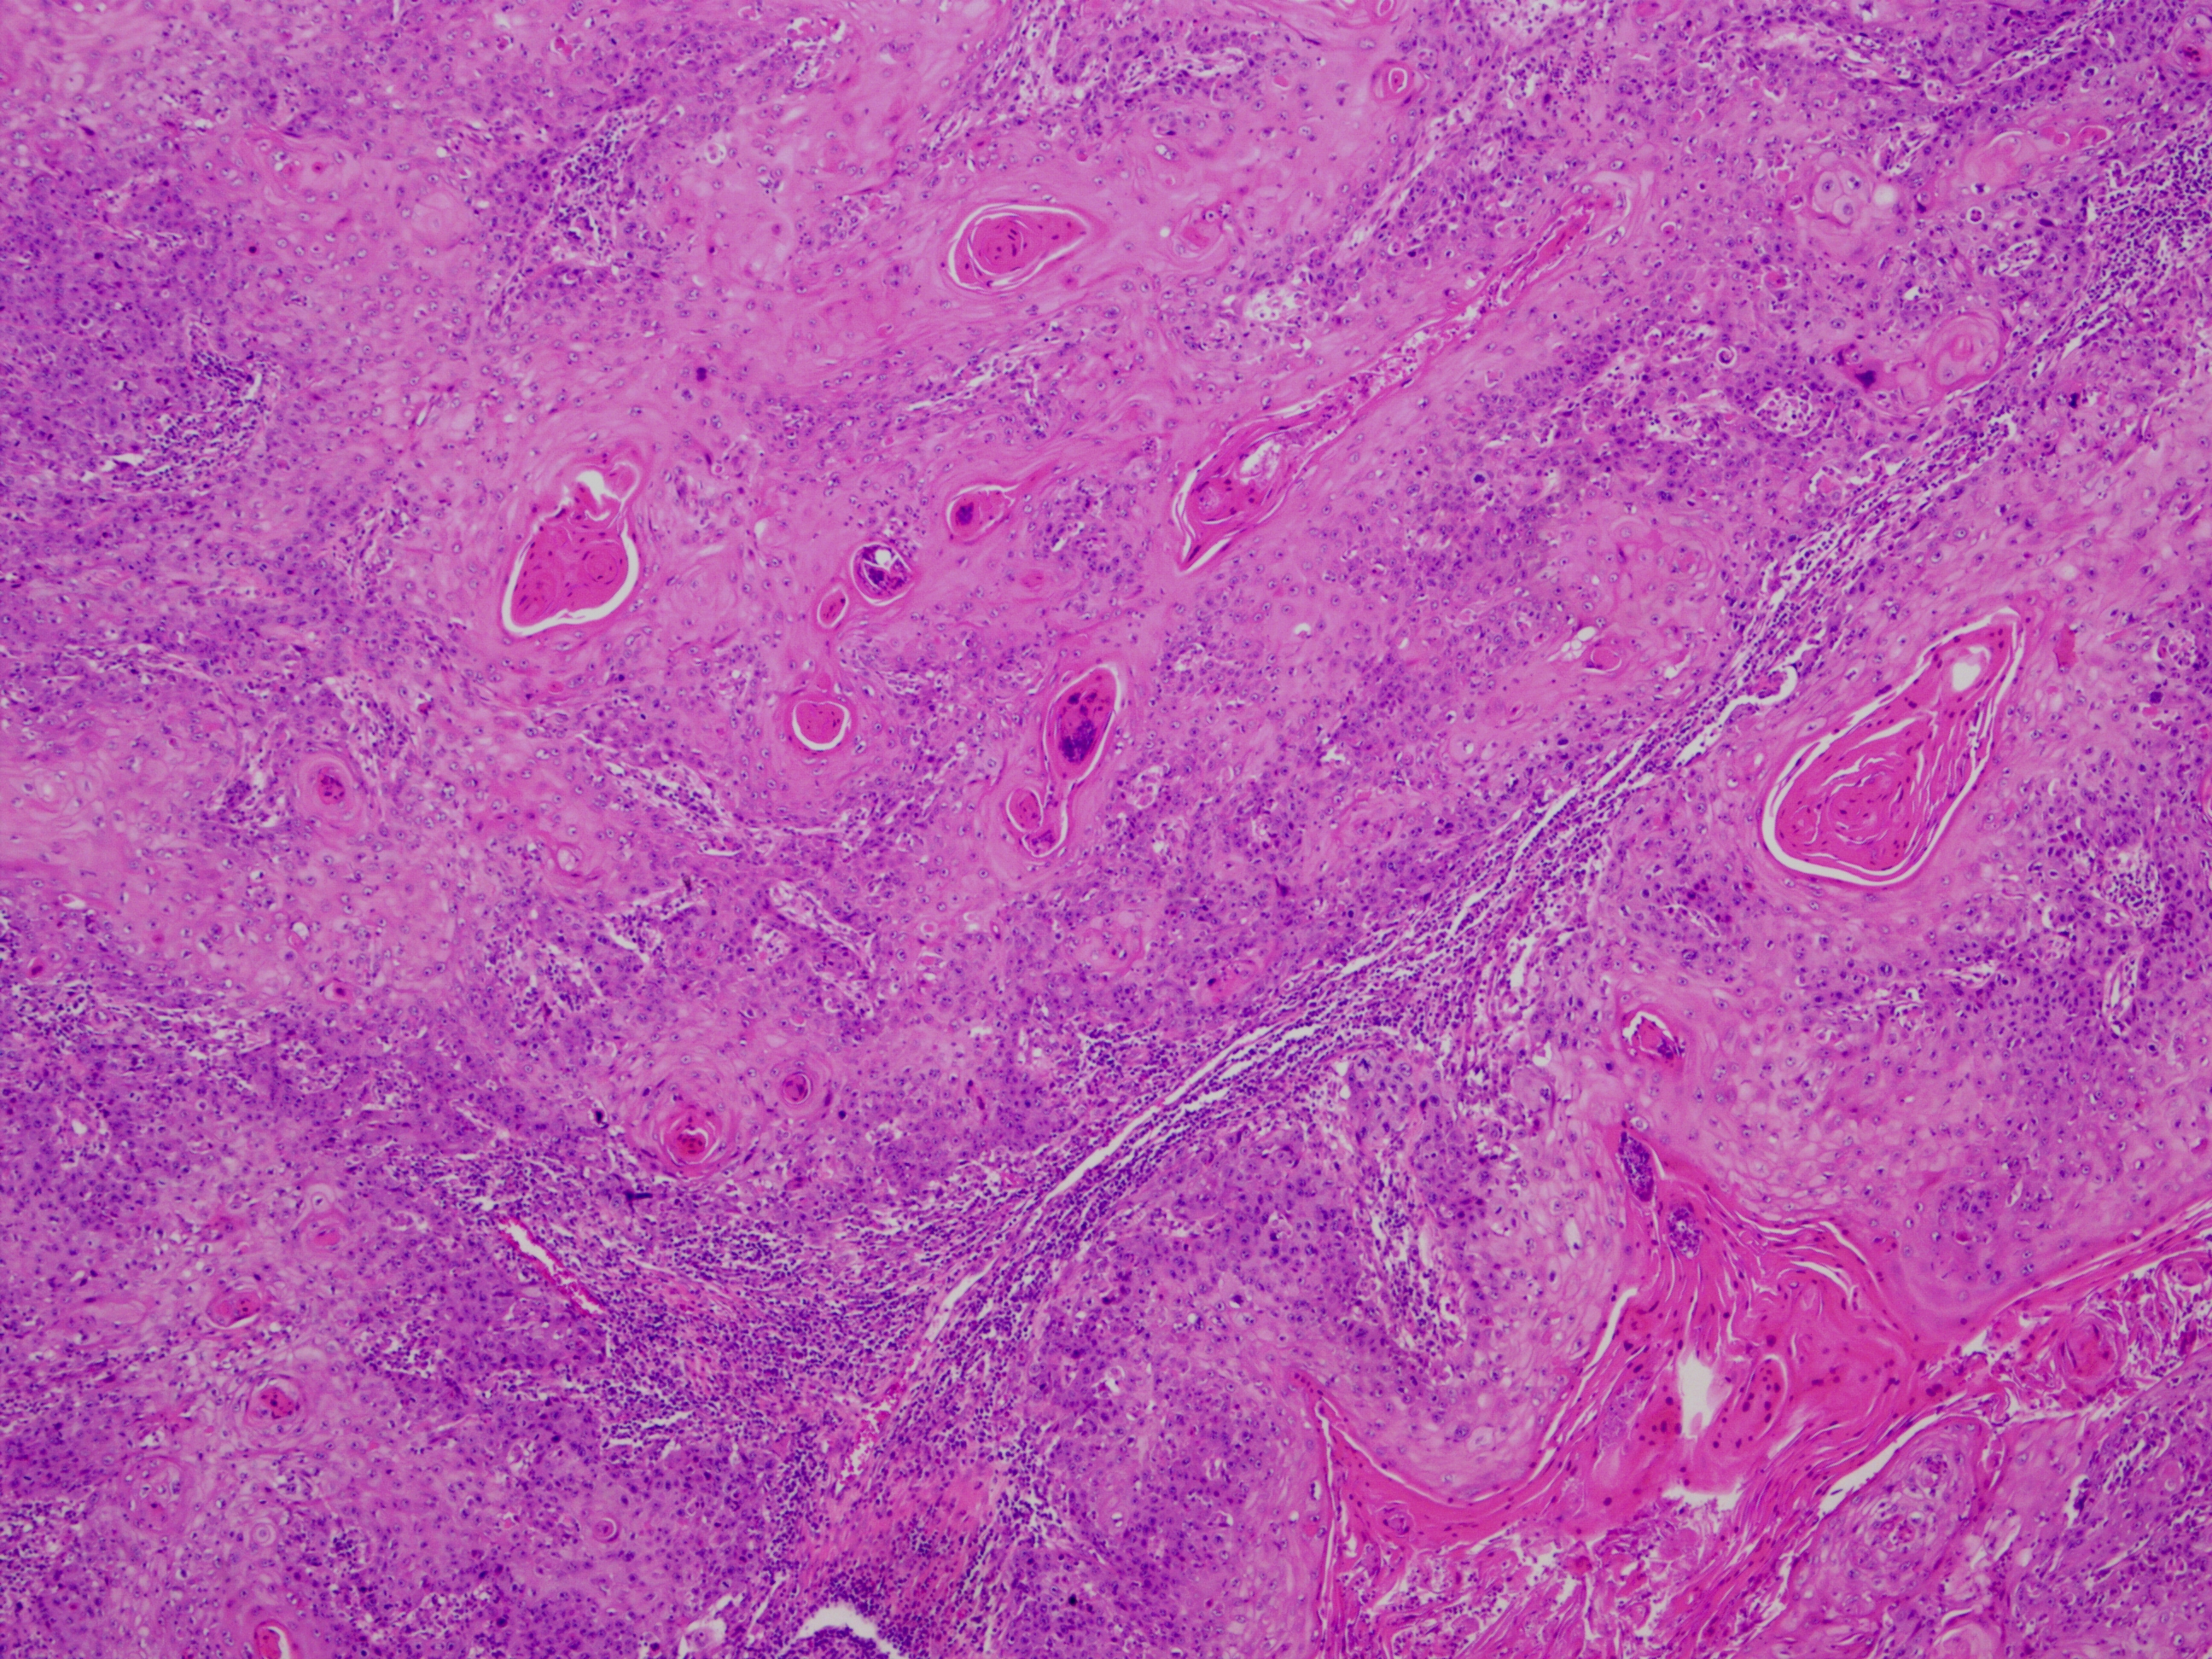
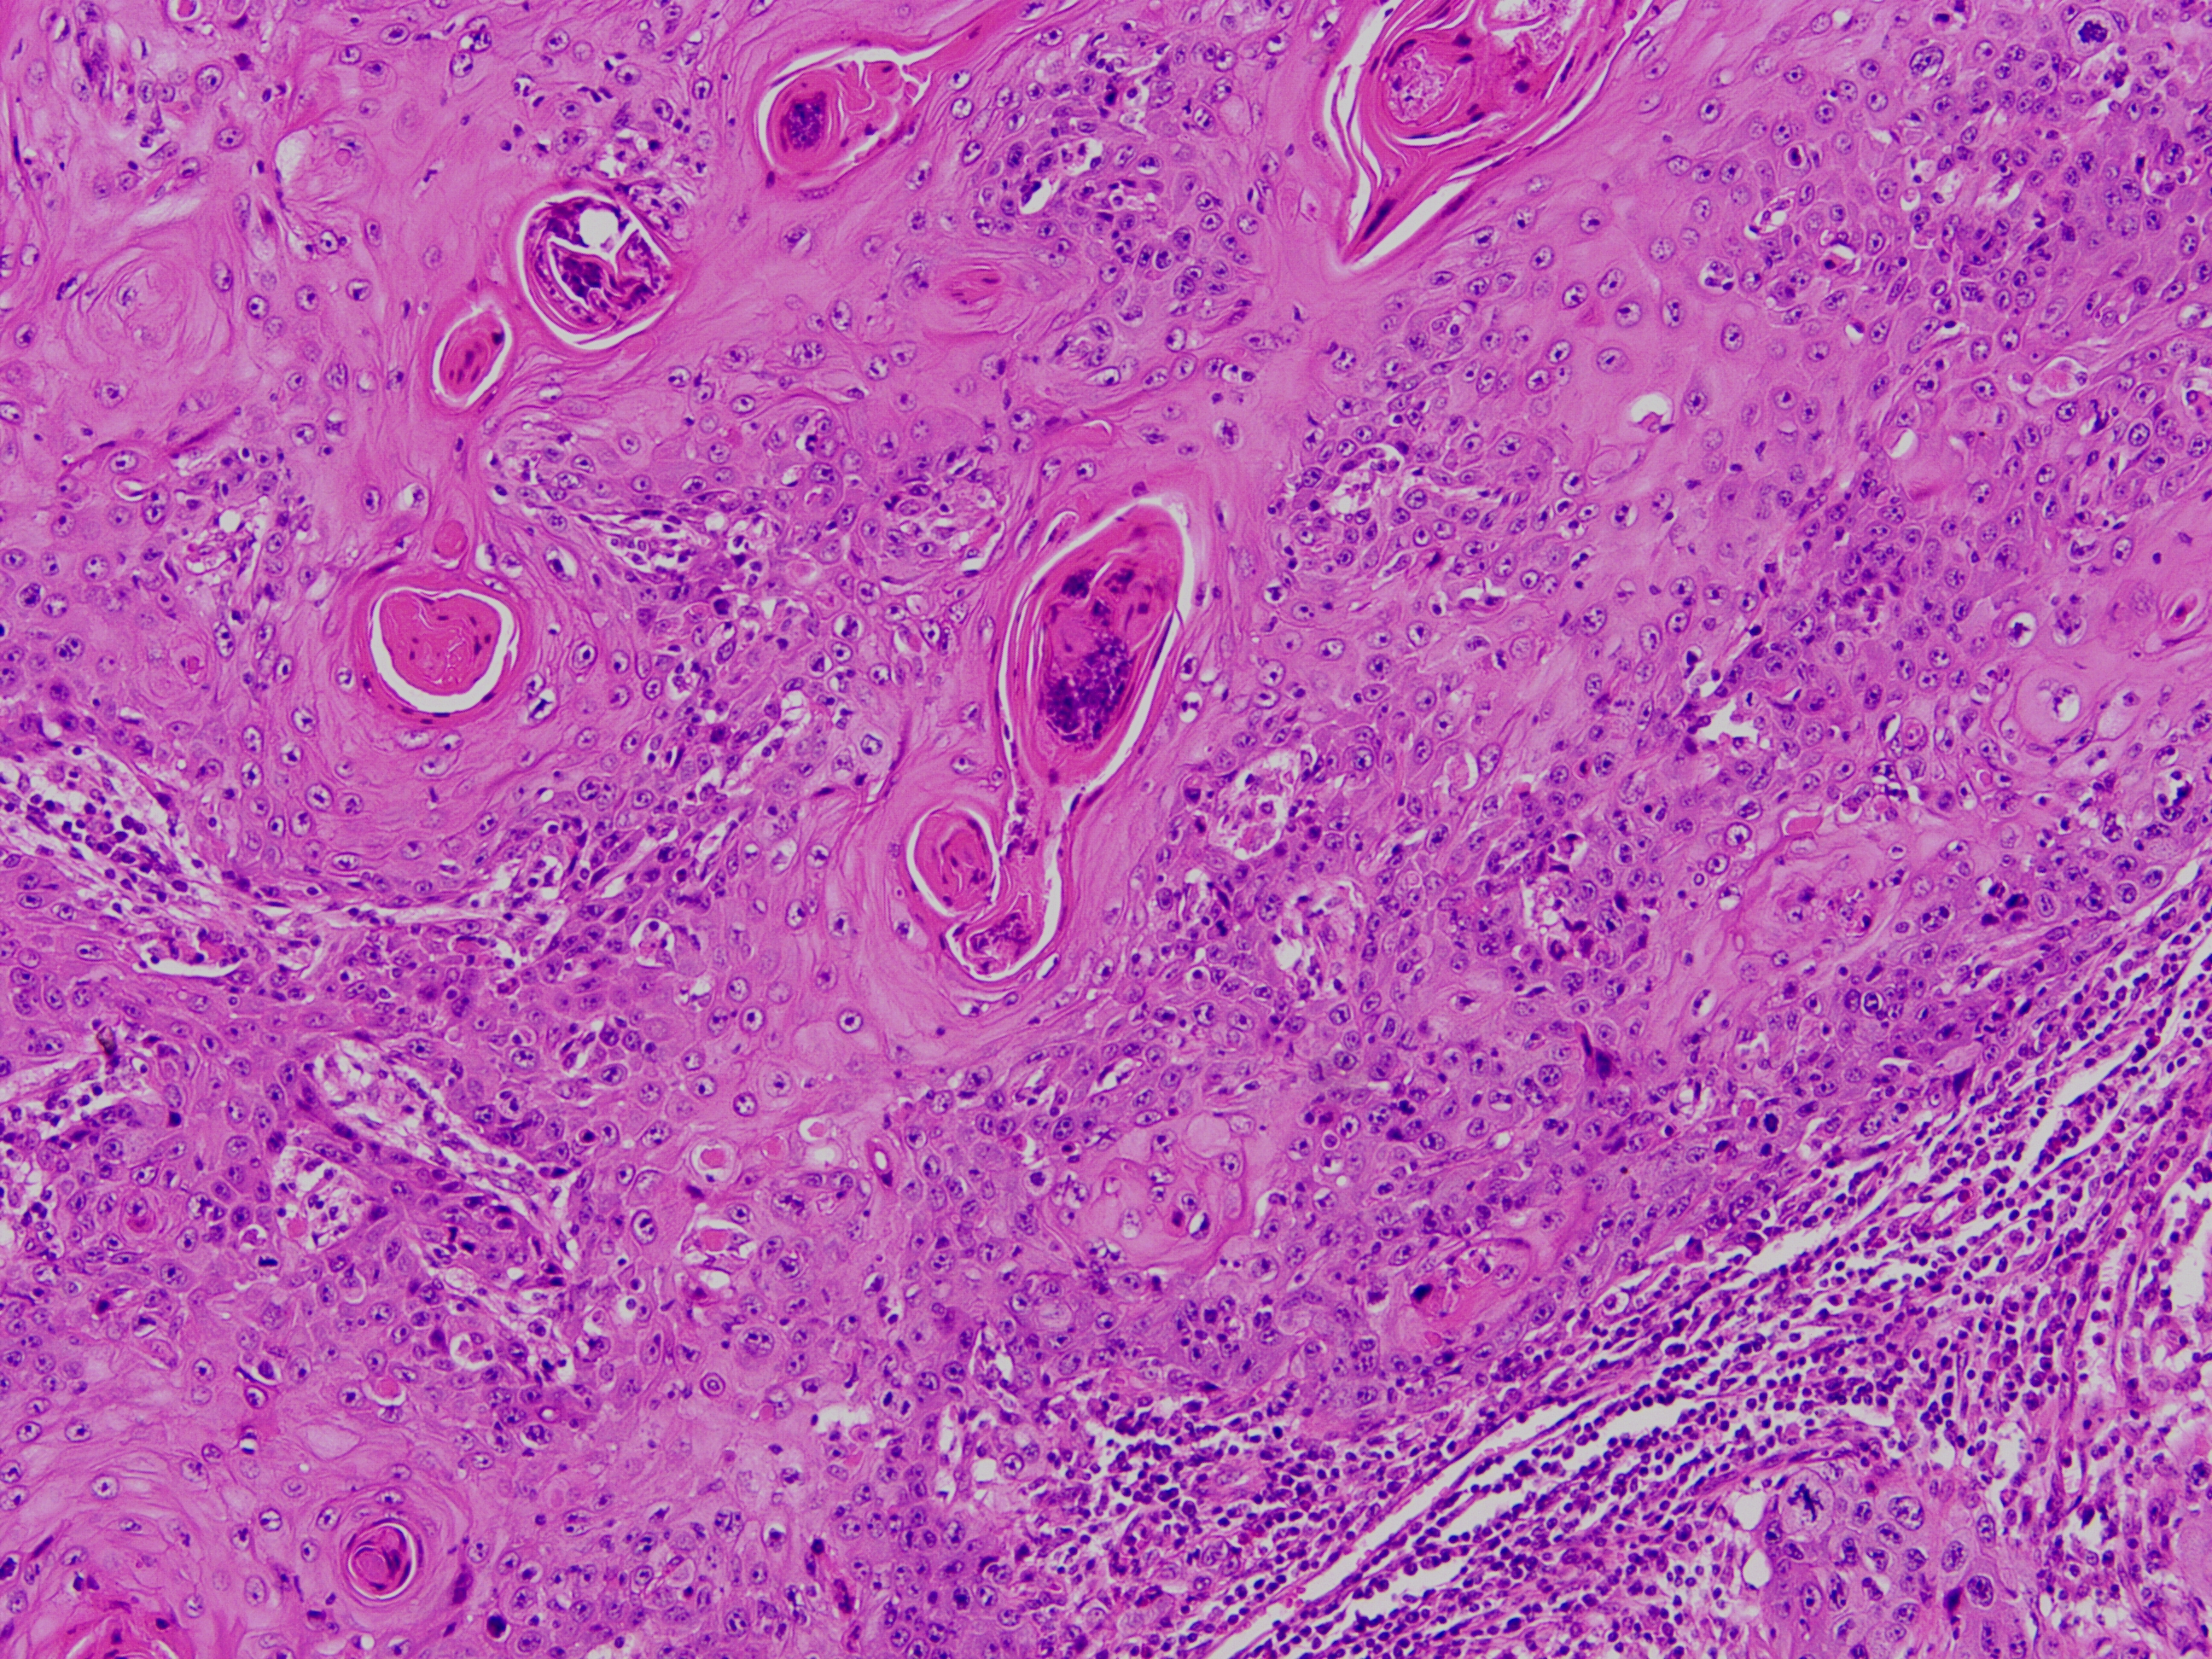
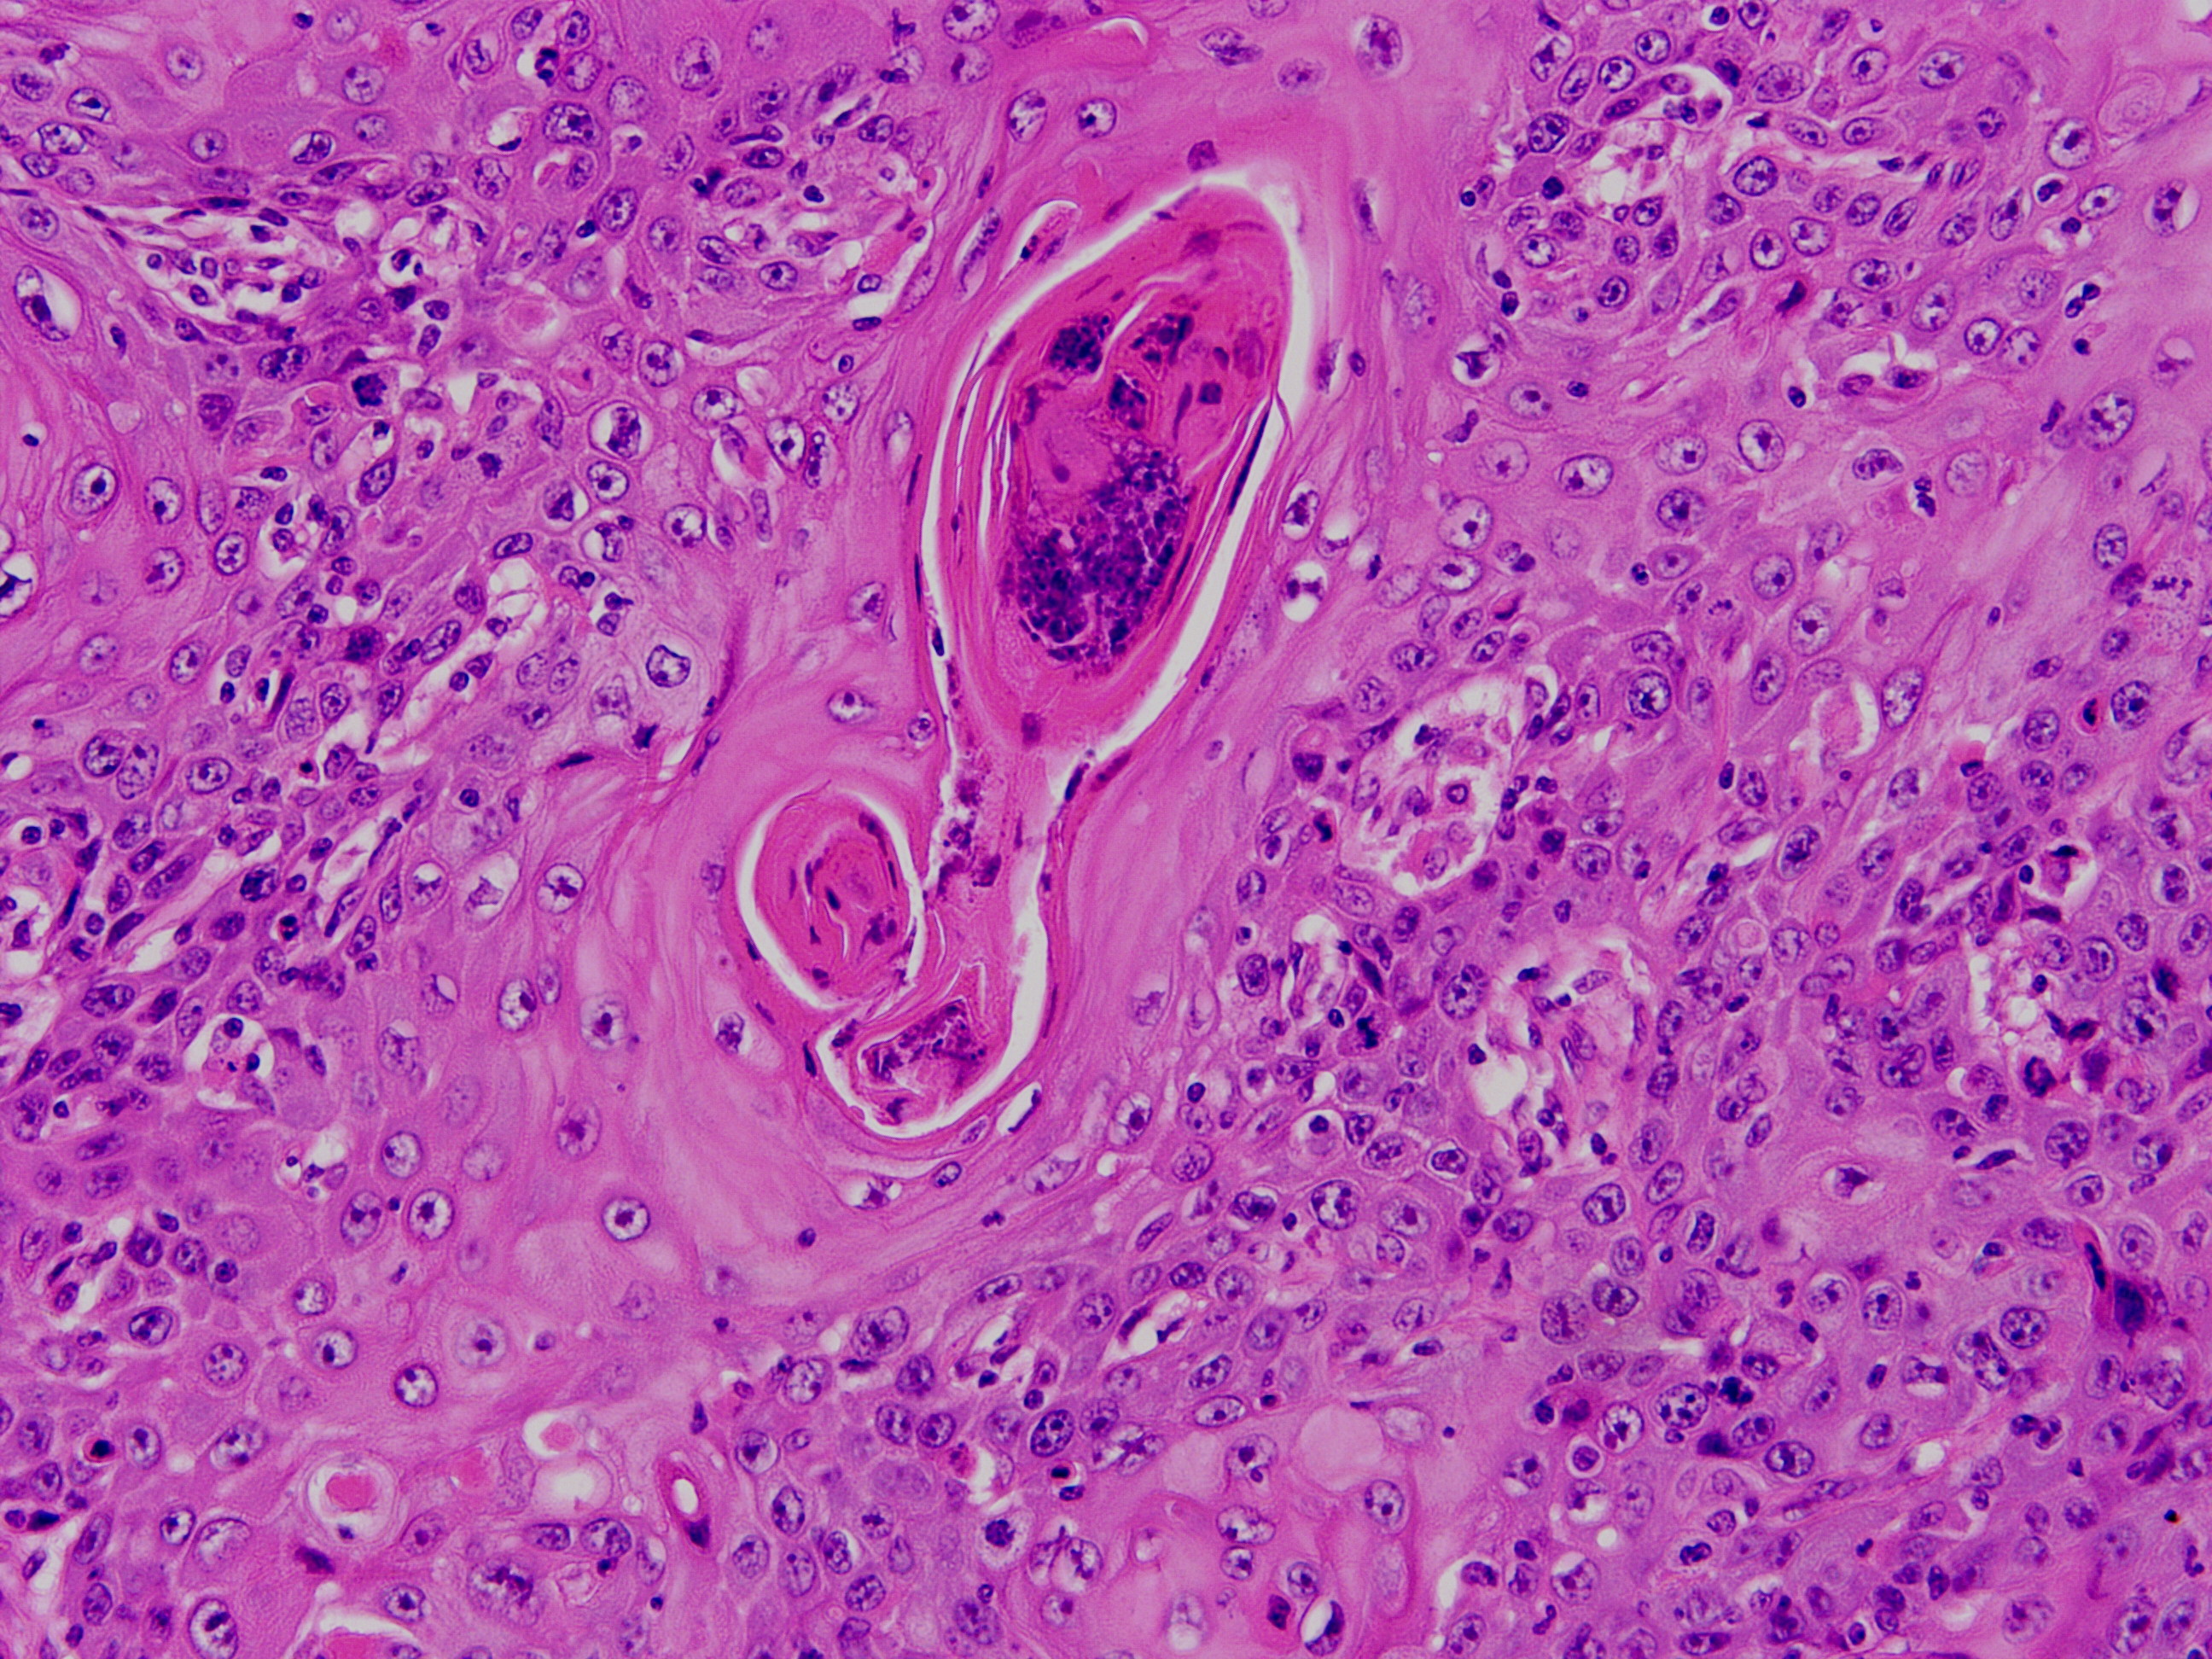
Light microscopy, hematoxylin and eosin stain, tissue from the gingiva or jaw. In view is the core of the tumor with objectives of 4×, 10× and 20×, in that order.
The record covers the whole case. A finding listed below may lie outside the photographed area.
Diagnosis: oral squamous cell carcinoma
Tumor differentiation: moderately differentiated
Perineural invasion: not recorded
Intravascular tumor emboli: not recorded
Lymph node metastasis: not recorded
Surgical margin: clear of tumor